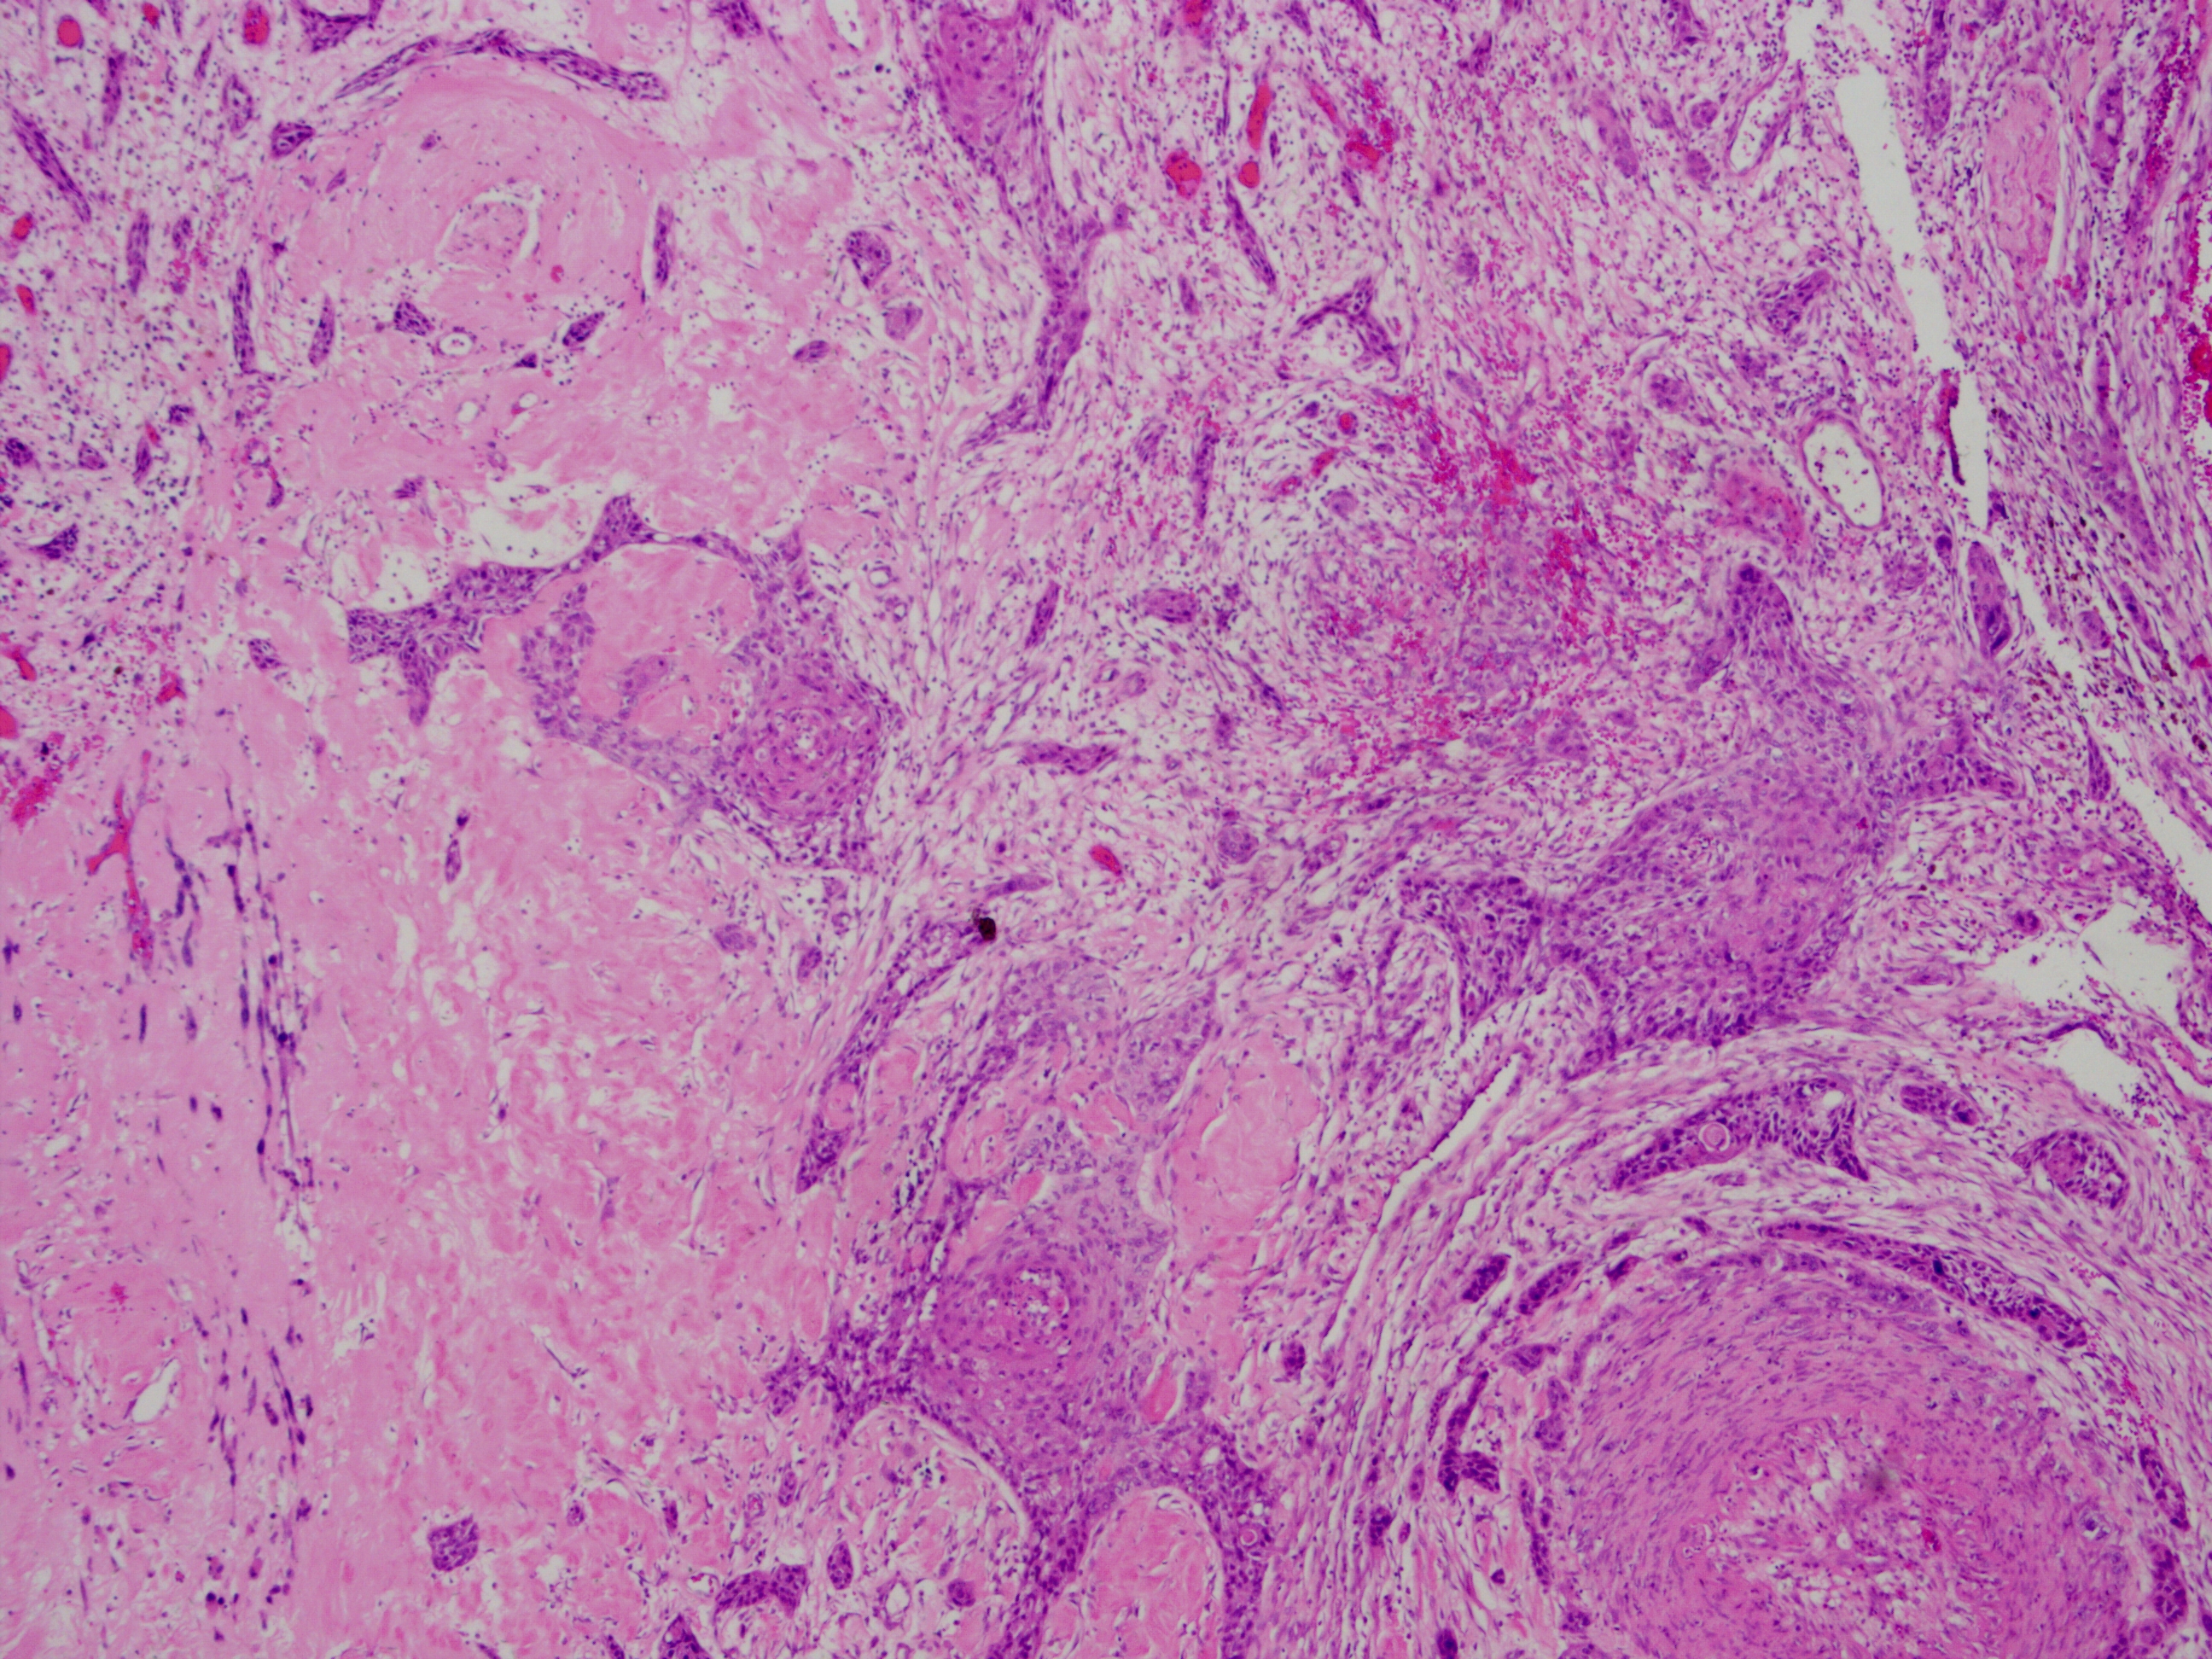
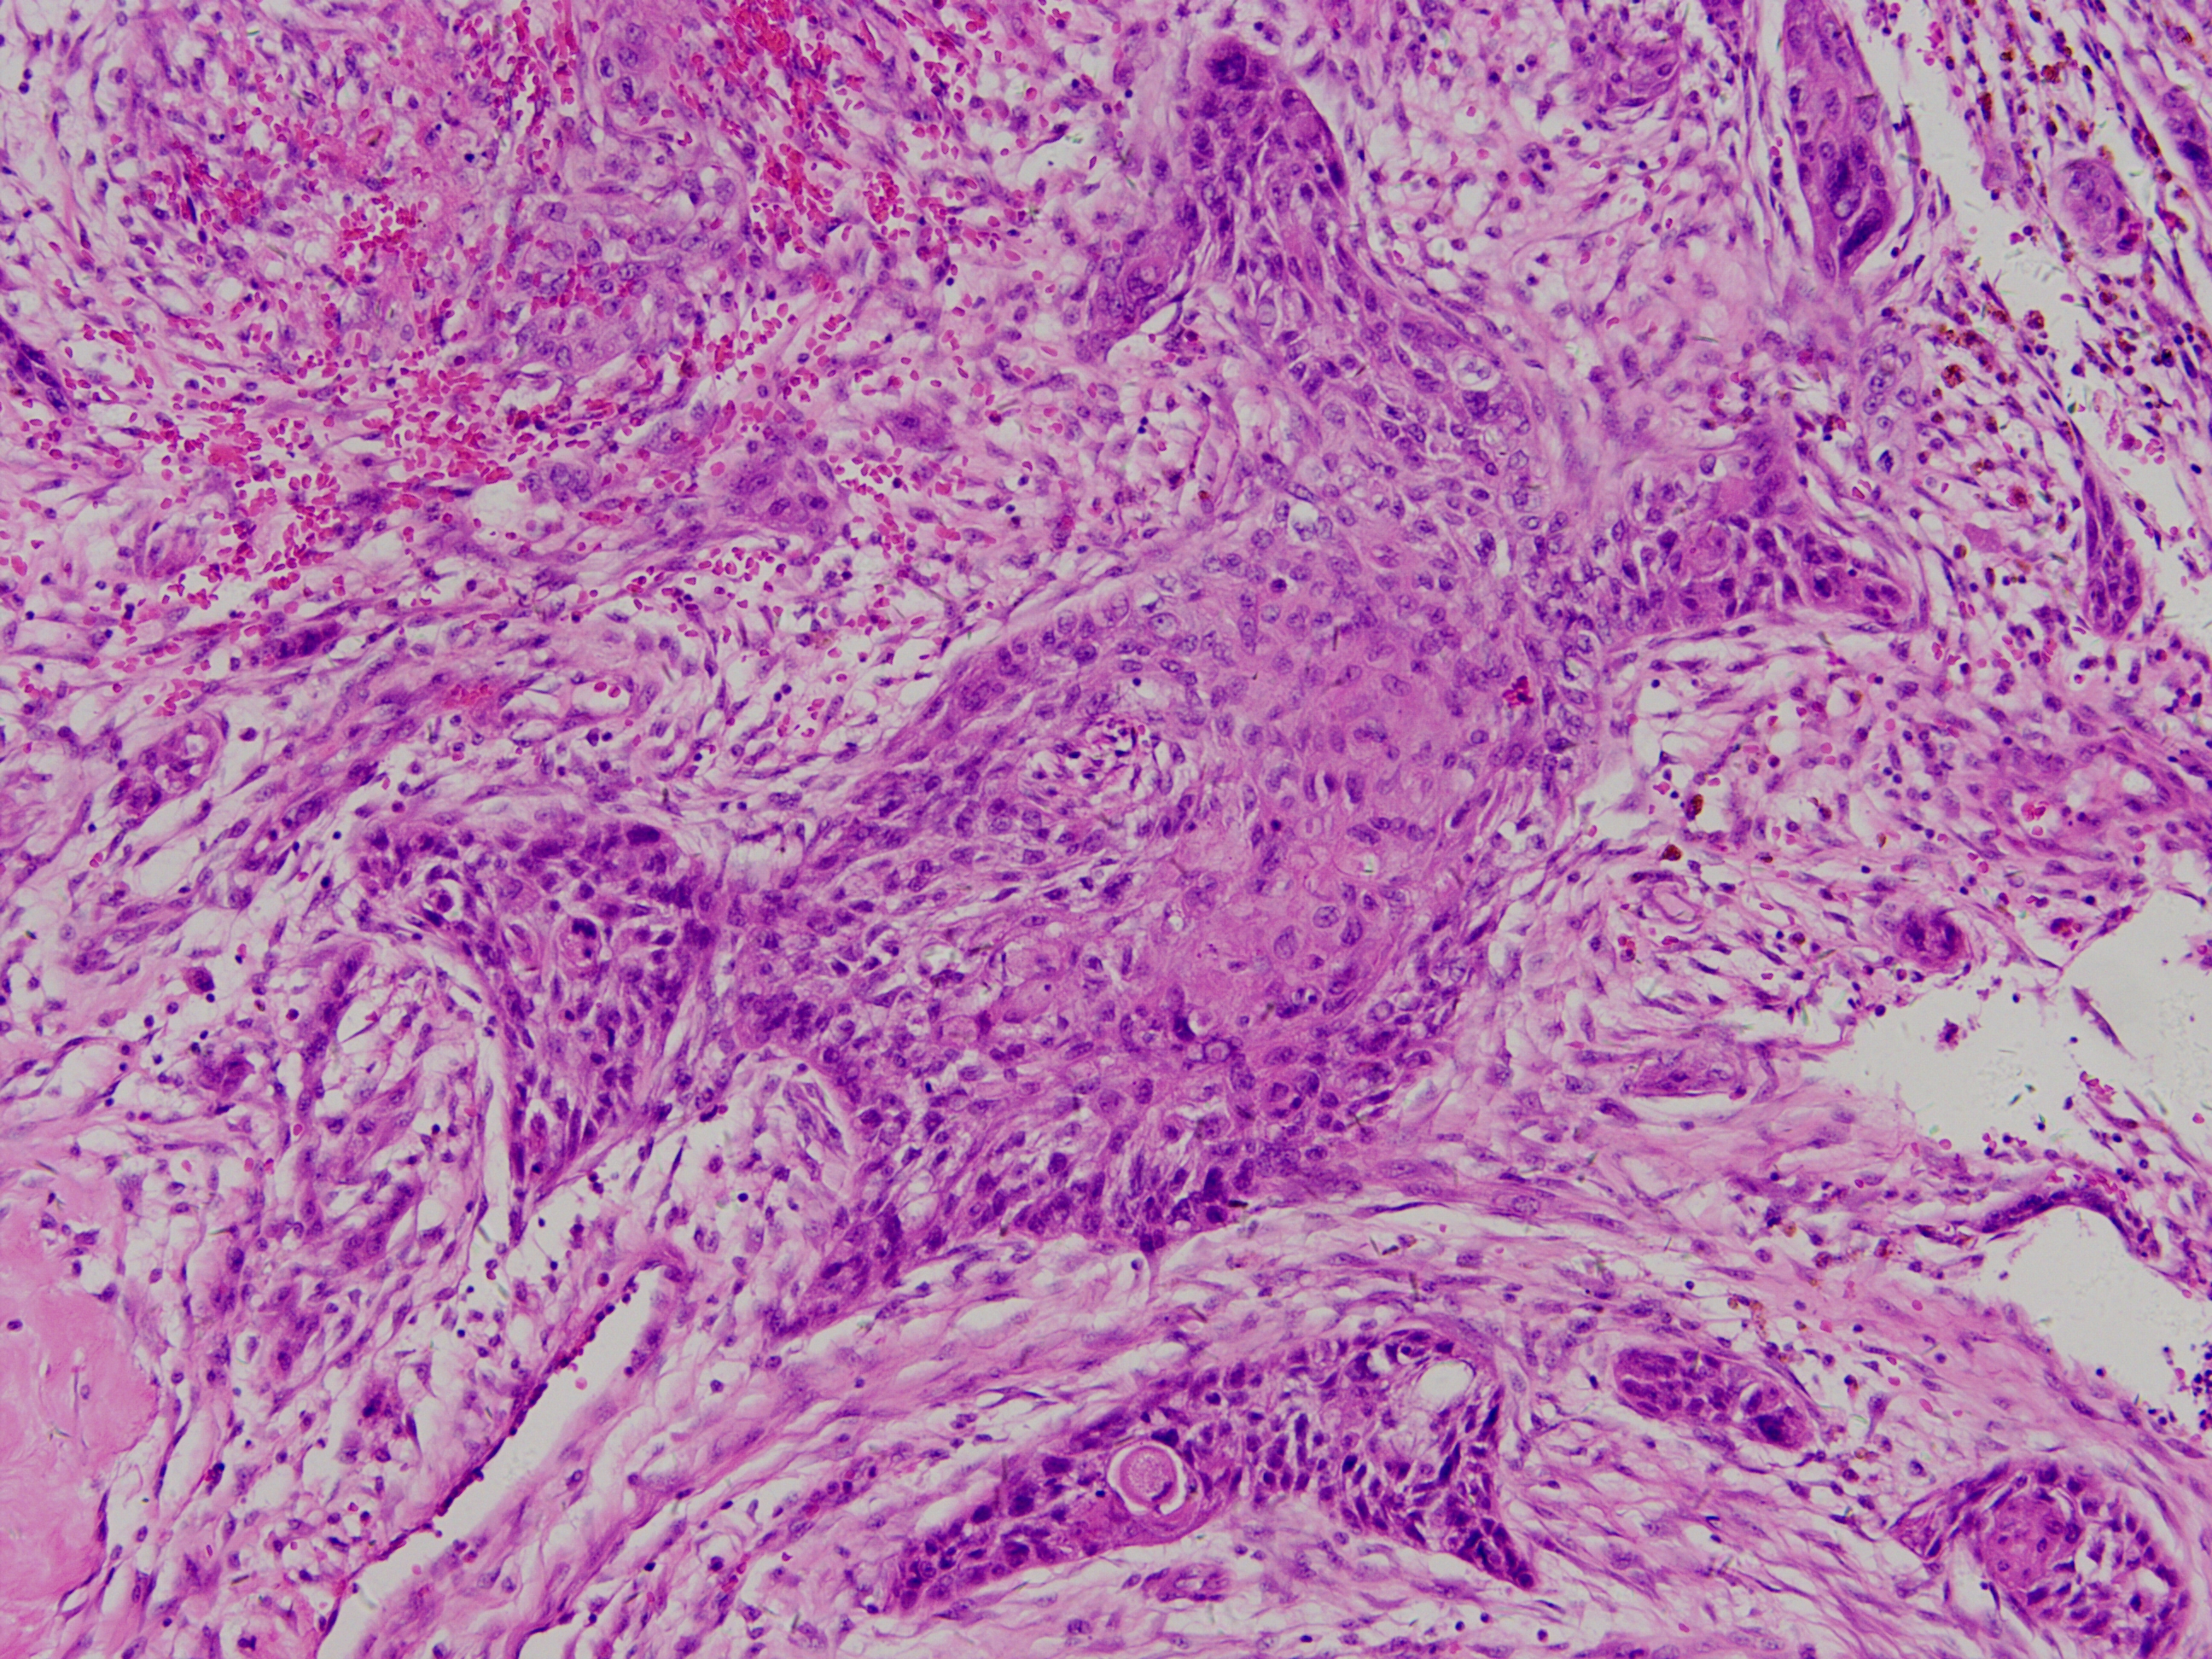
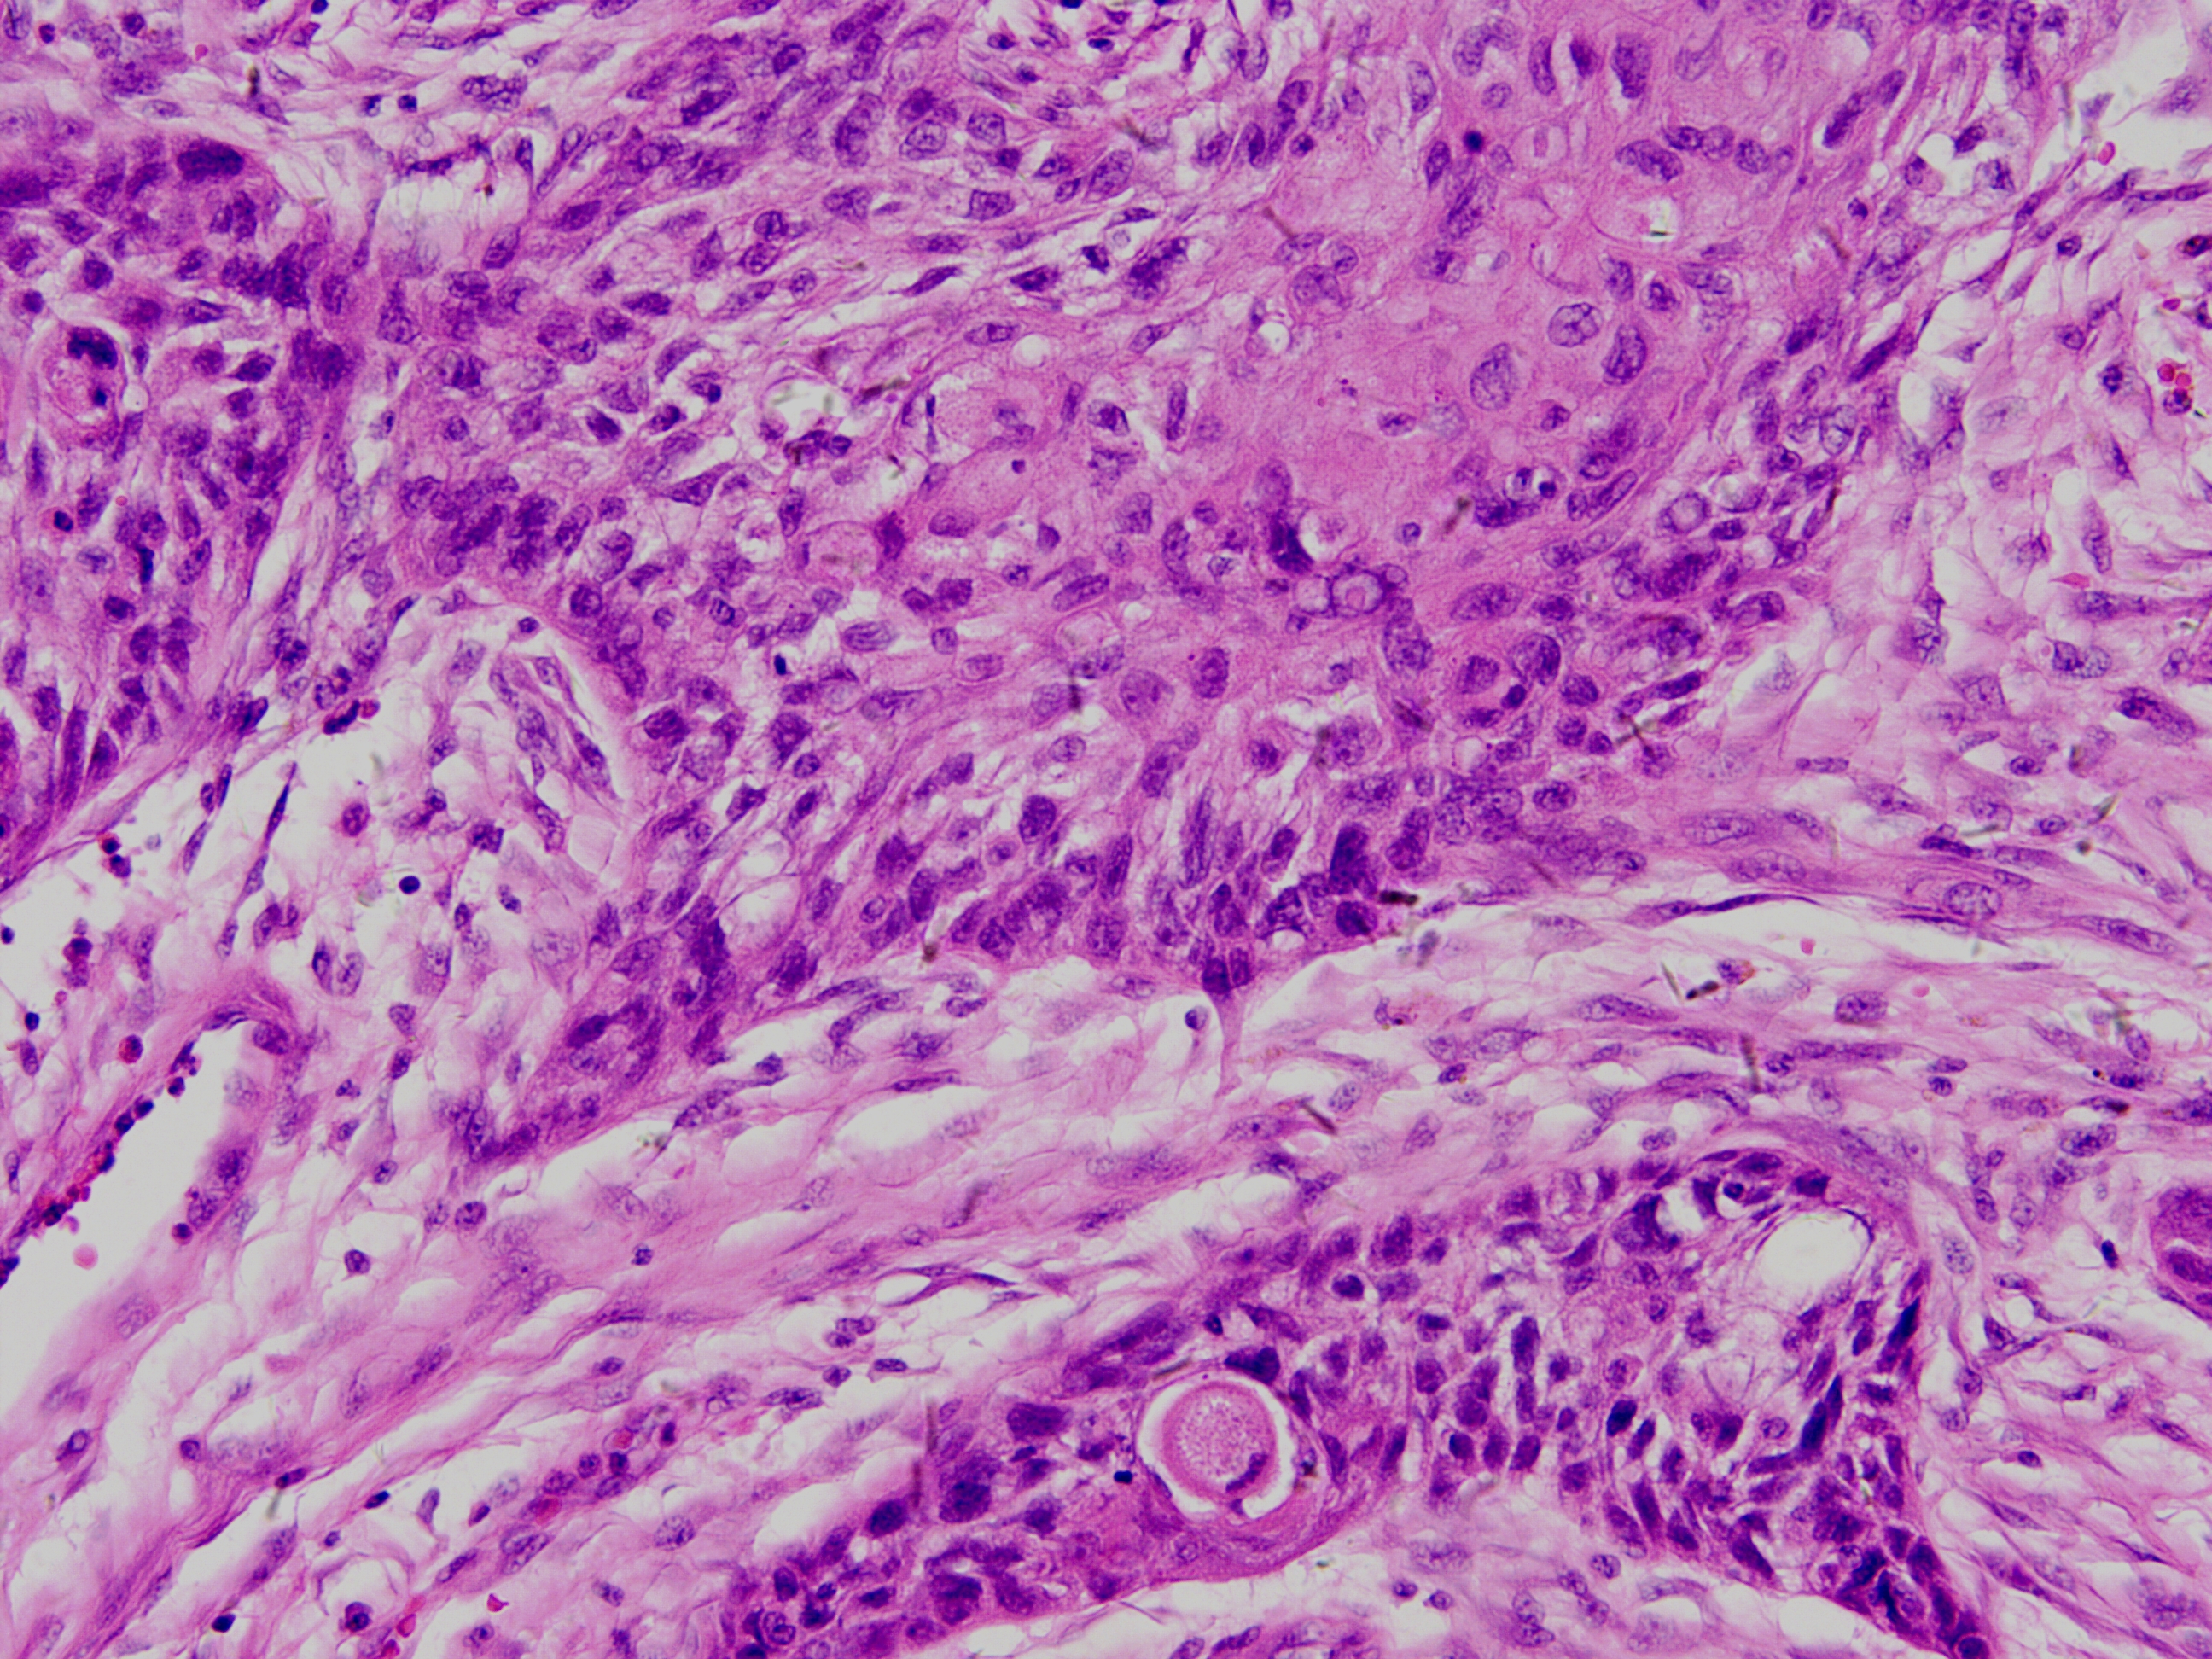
H&E-stained tissue from a patient who had surgery for a lesion of the inner cheek. The photos show the center of the lesion using 4x, 10x and 20x objectives, in that order.
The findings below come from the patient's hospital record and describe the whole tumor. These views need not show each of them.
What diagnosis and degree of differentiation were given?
Moderately differentiated oral squamous cell carcinoma.
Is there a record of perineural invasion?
Yes.
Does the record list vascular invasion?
No, none was recorded.
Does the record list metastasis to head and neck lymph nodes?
No, none was recorded.
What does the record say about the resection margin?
Clear of tumor.